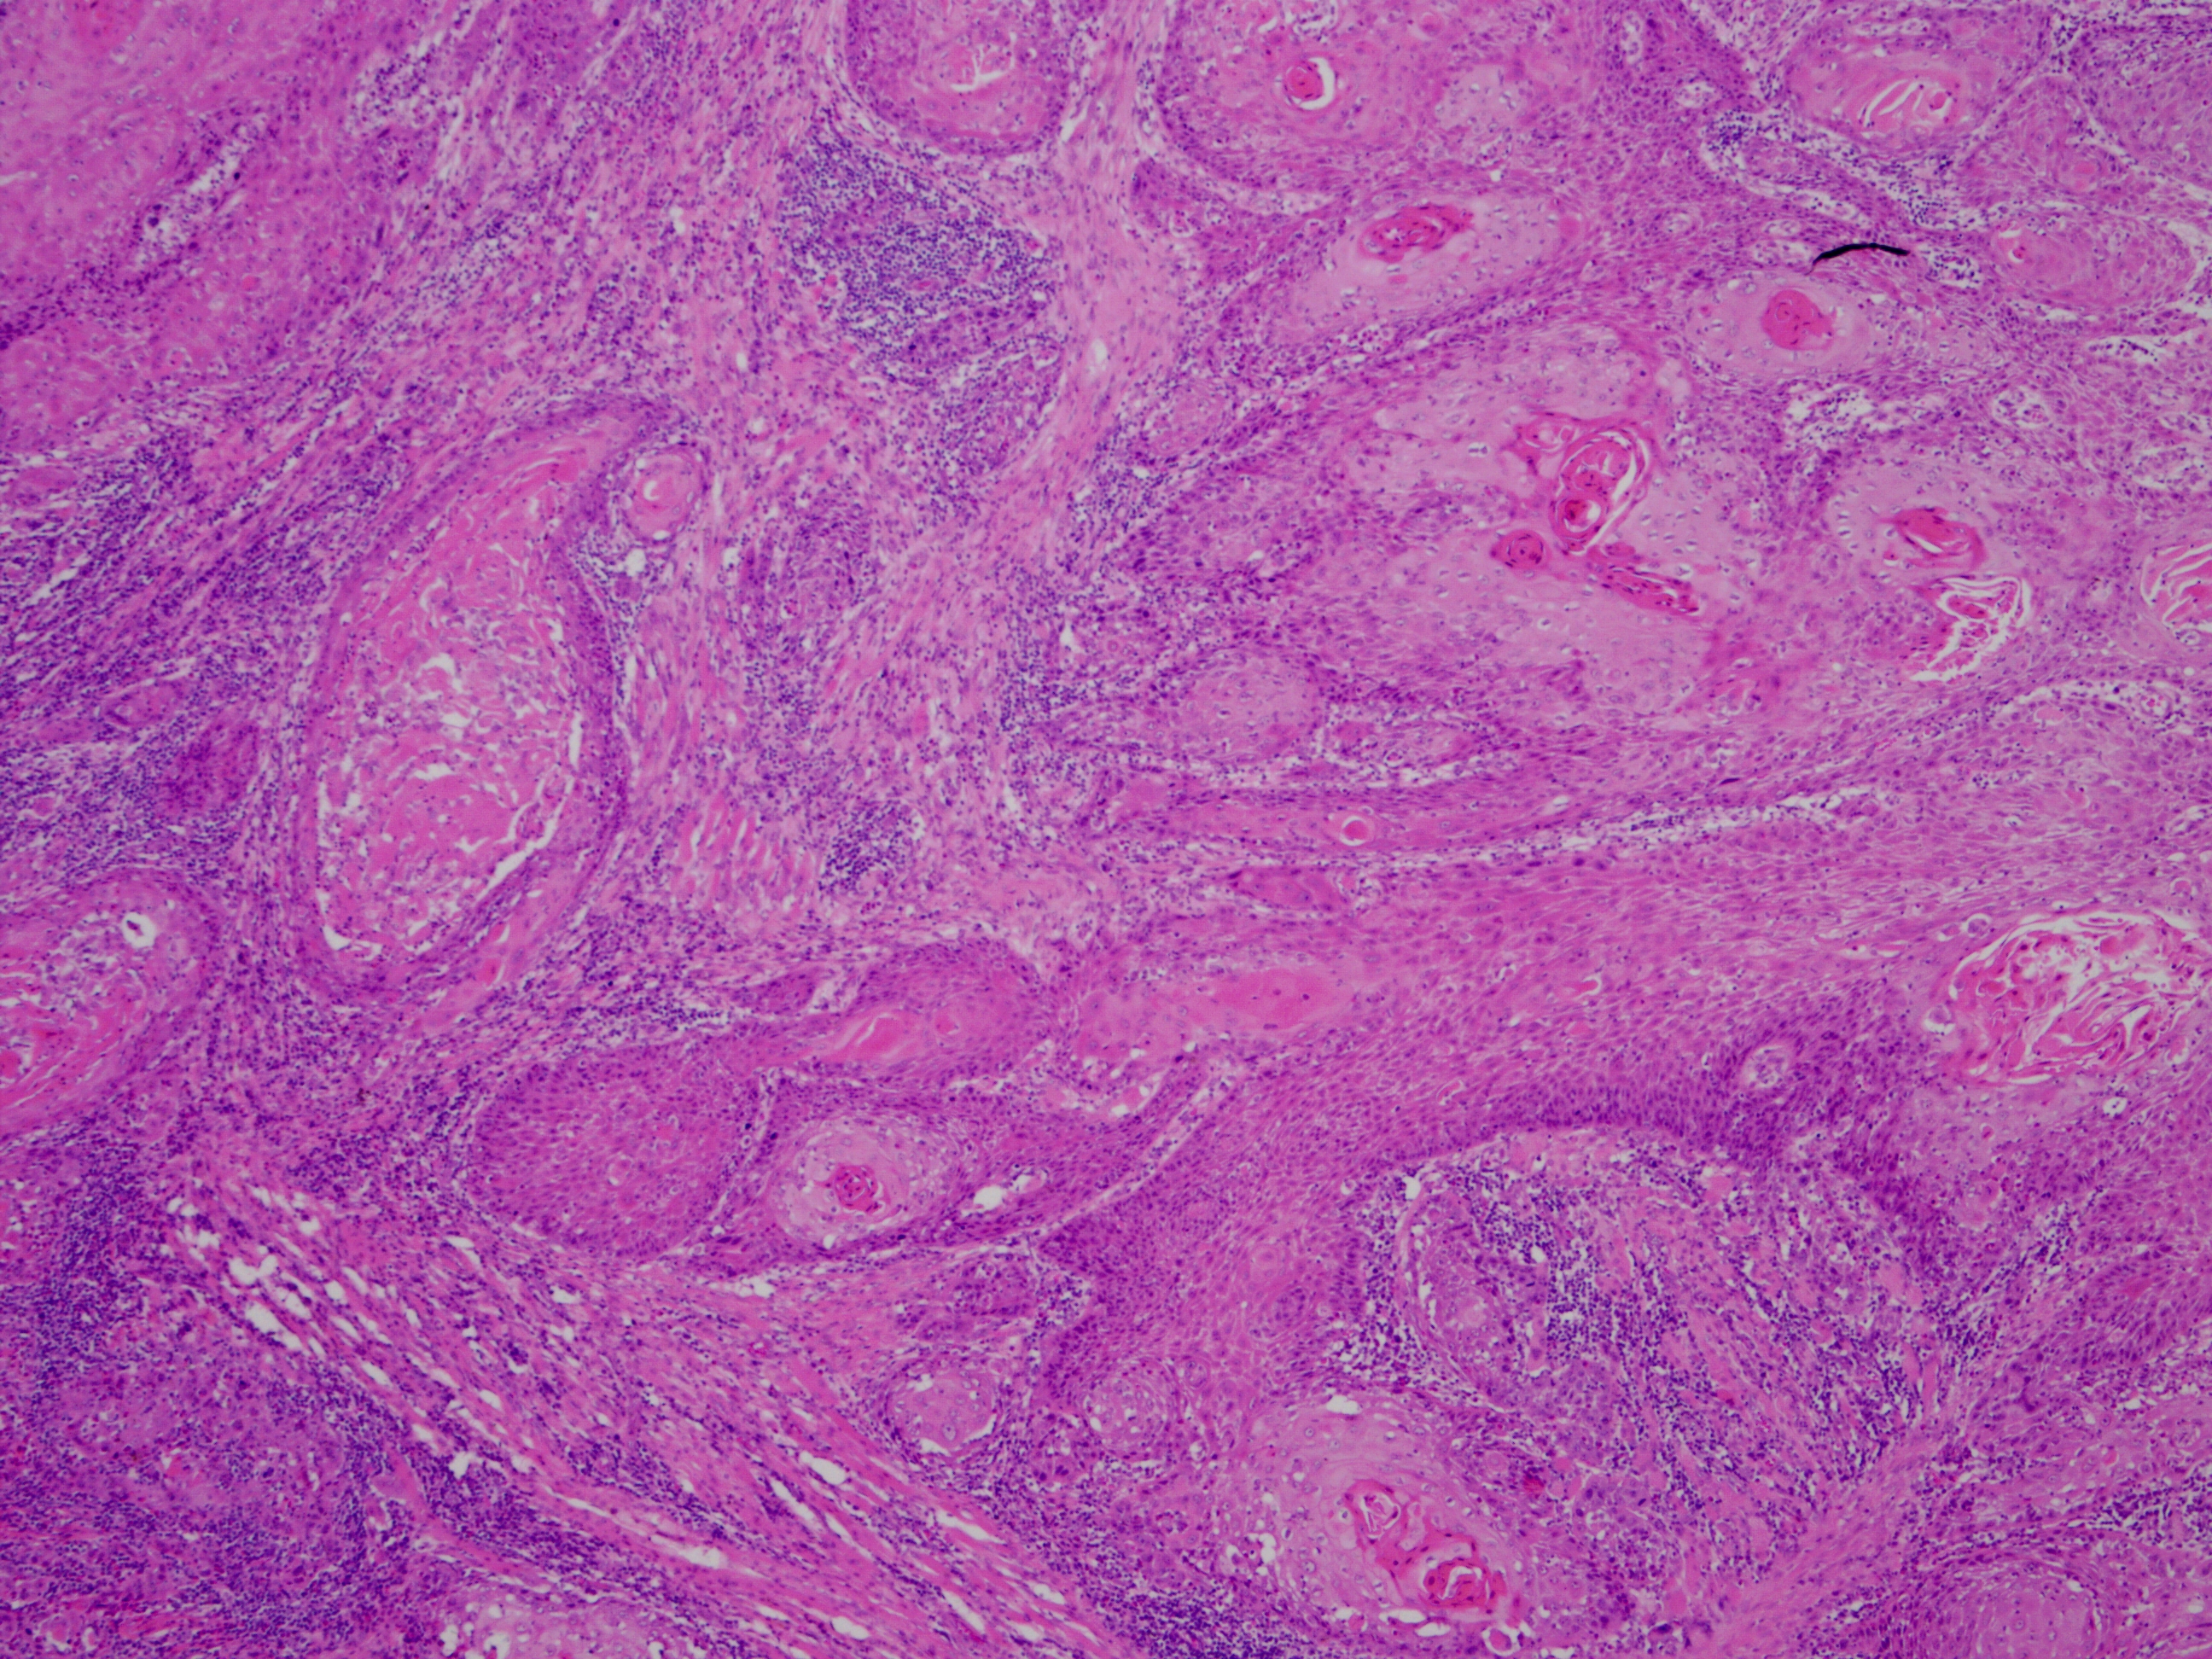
Figure 1. H&E, ×40.
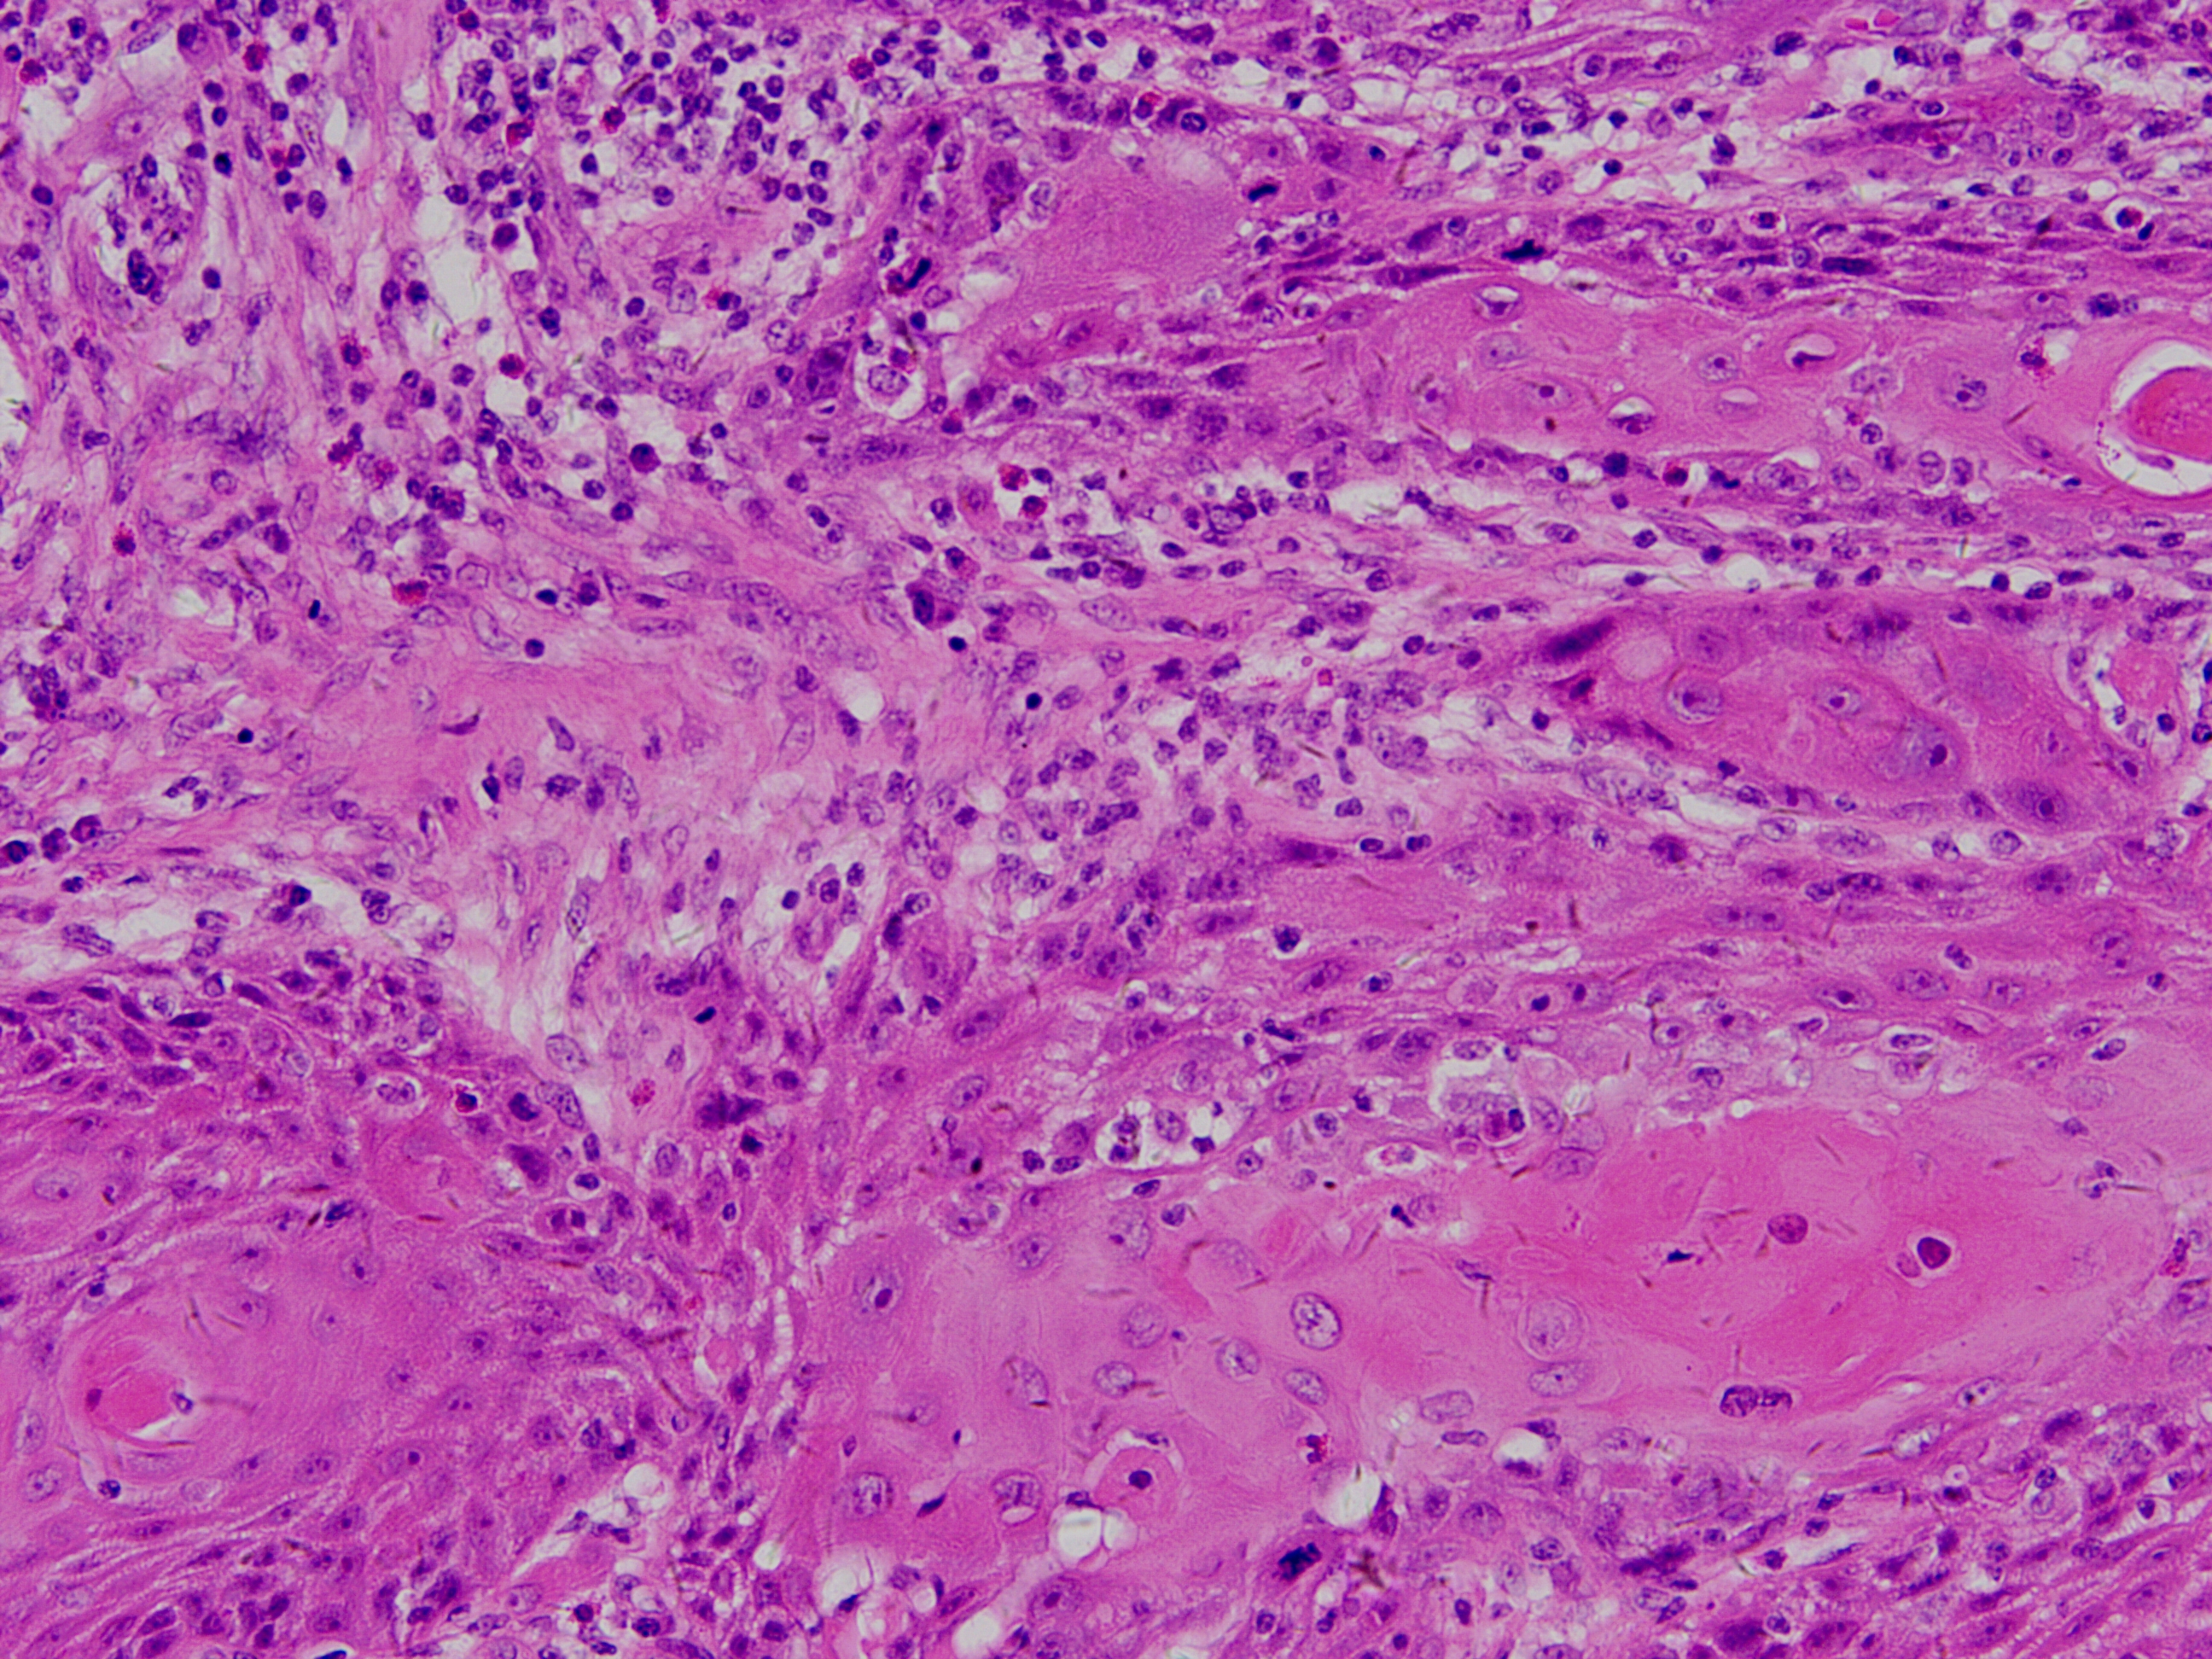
Figure 2. H&E, ×200.
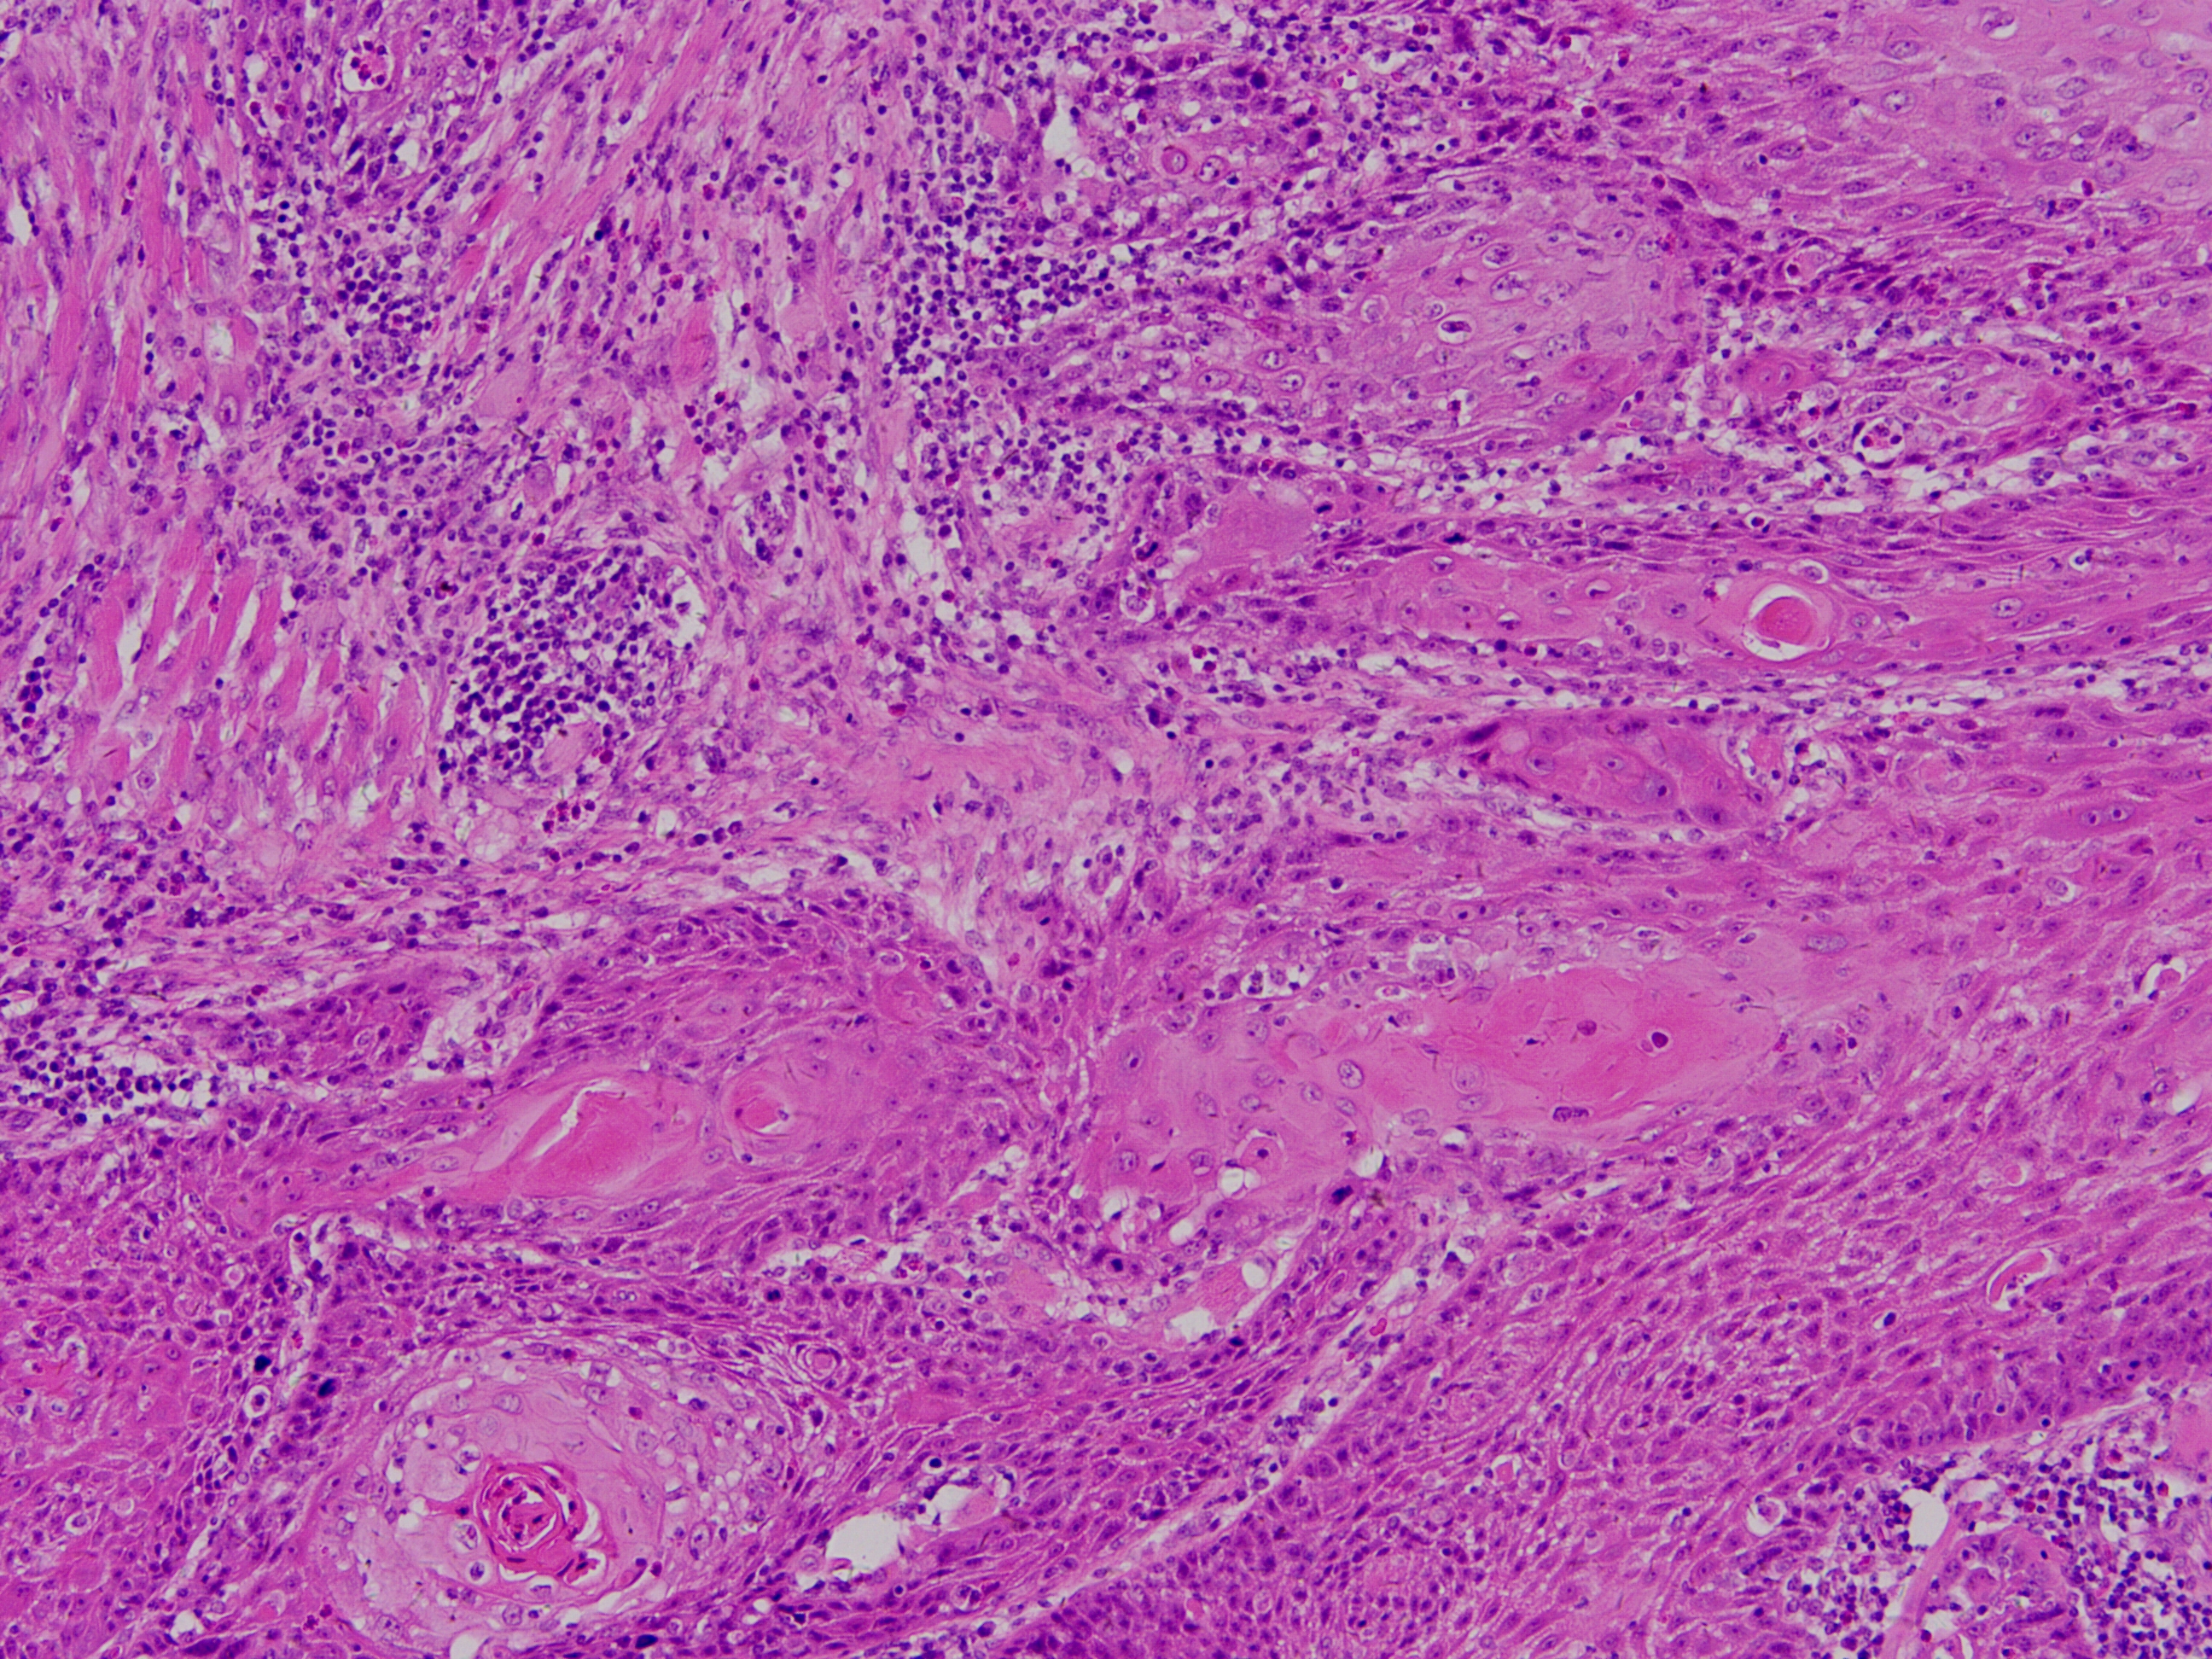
Figure 3. H&E, ×100.
Light microscopy, hematoxylin and eosin stain, tissue from the oropharynx or palate. In view is the tumor core.
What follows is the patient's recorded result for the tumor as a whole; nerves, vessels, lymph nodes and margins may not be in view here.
{
  "diagnosis": "squamous cell carcinoma",
  "differentiation": "moderately differentiated",
  "recorded_in_chart": {
    "vascular_invasion": false,
    "perineural_invasion": false,
    "lymph_node_metastasis": true,
    "surgical_margin": "clear of tumor"
  }
}